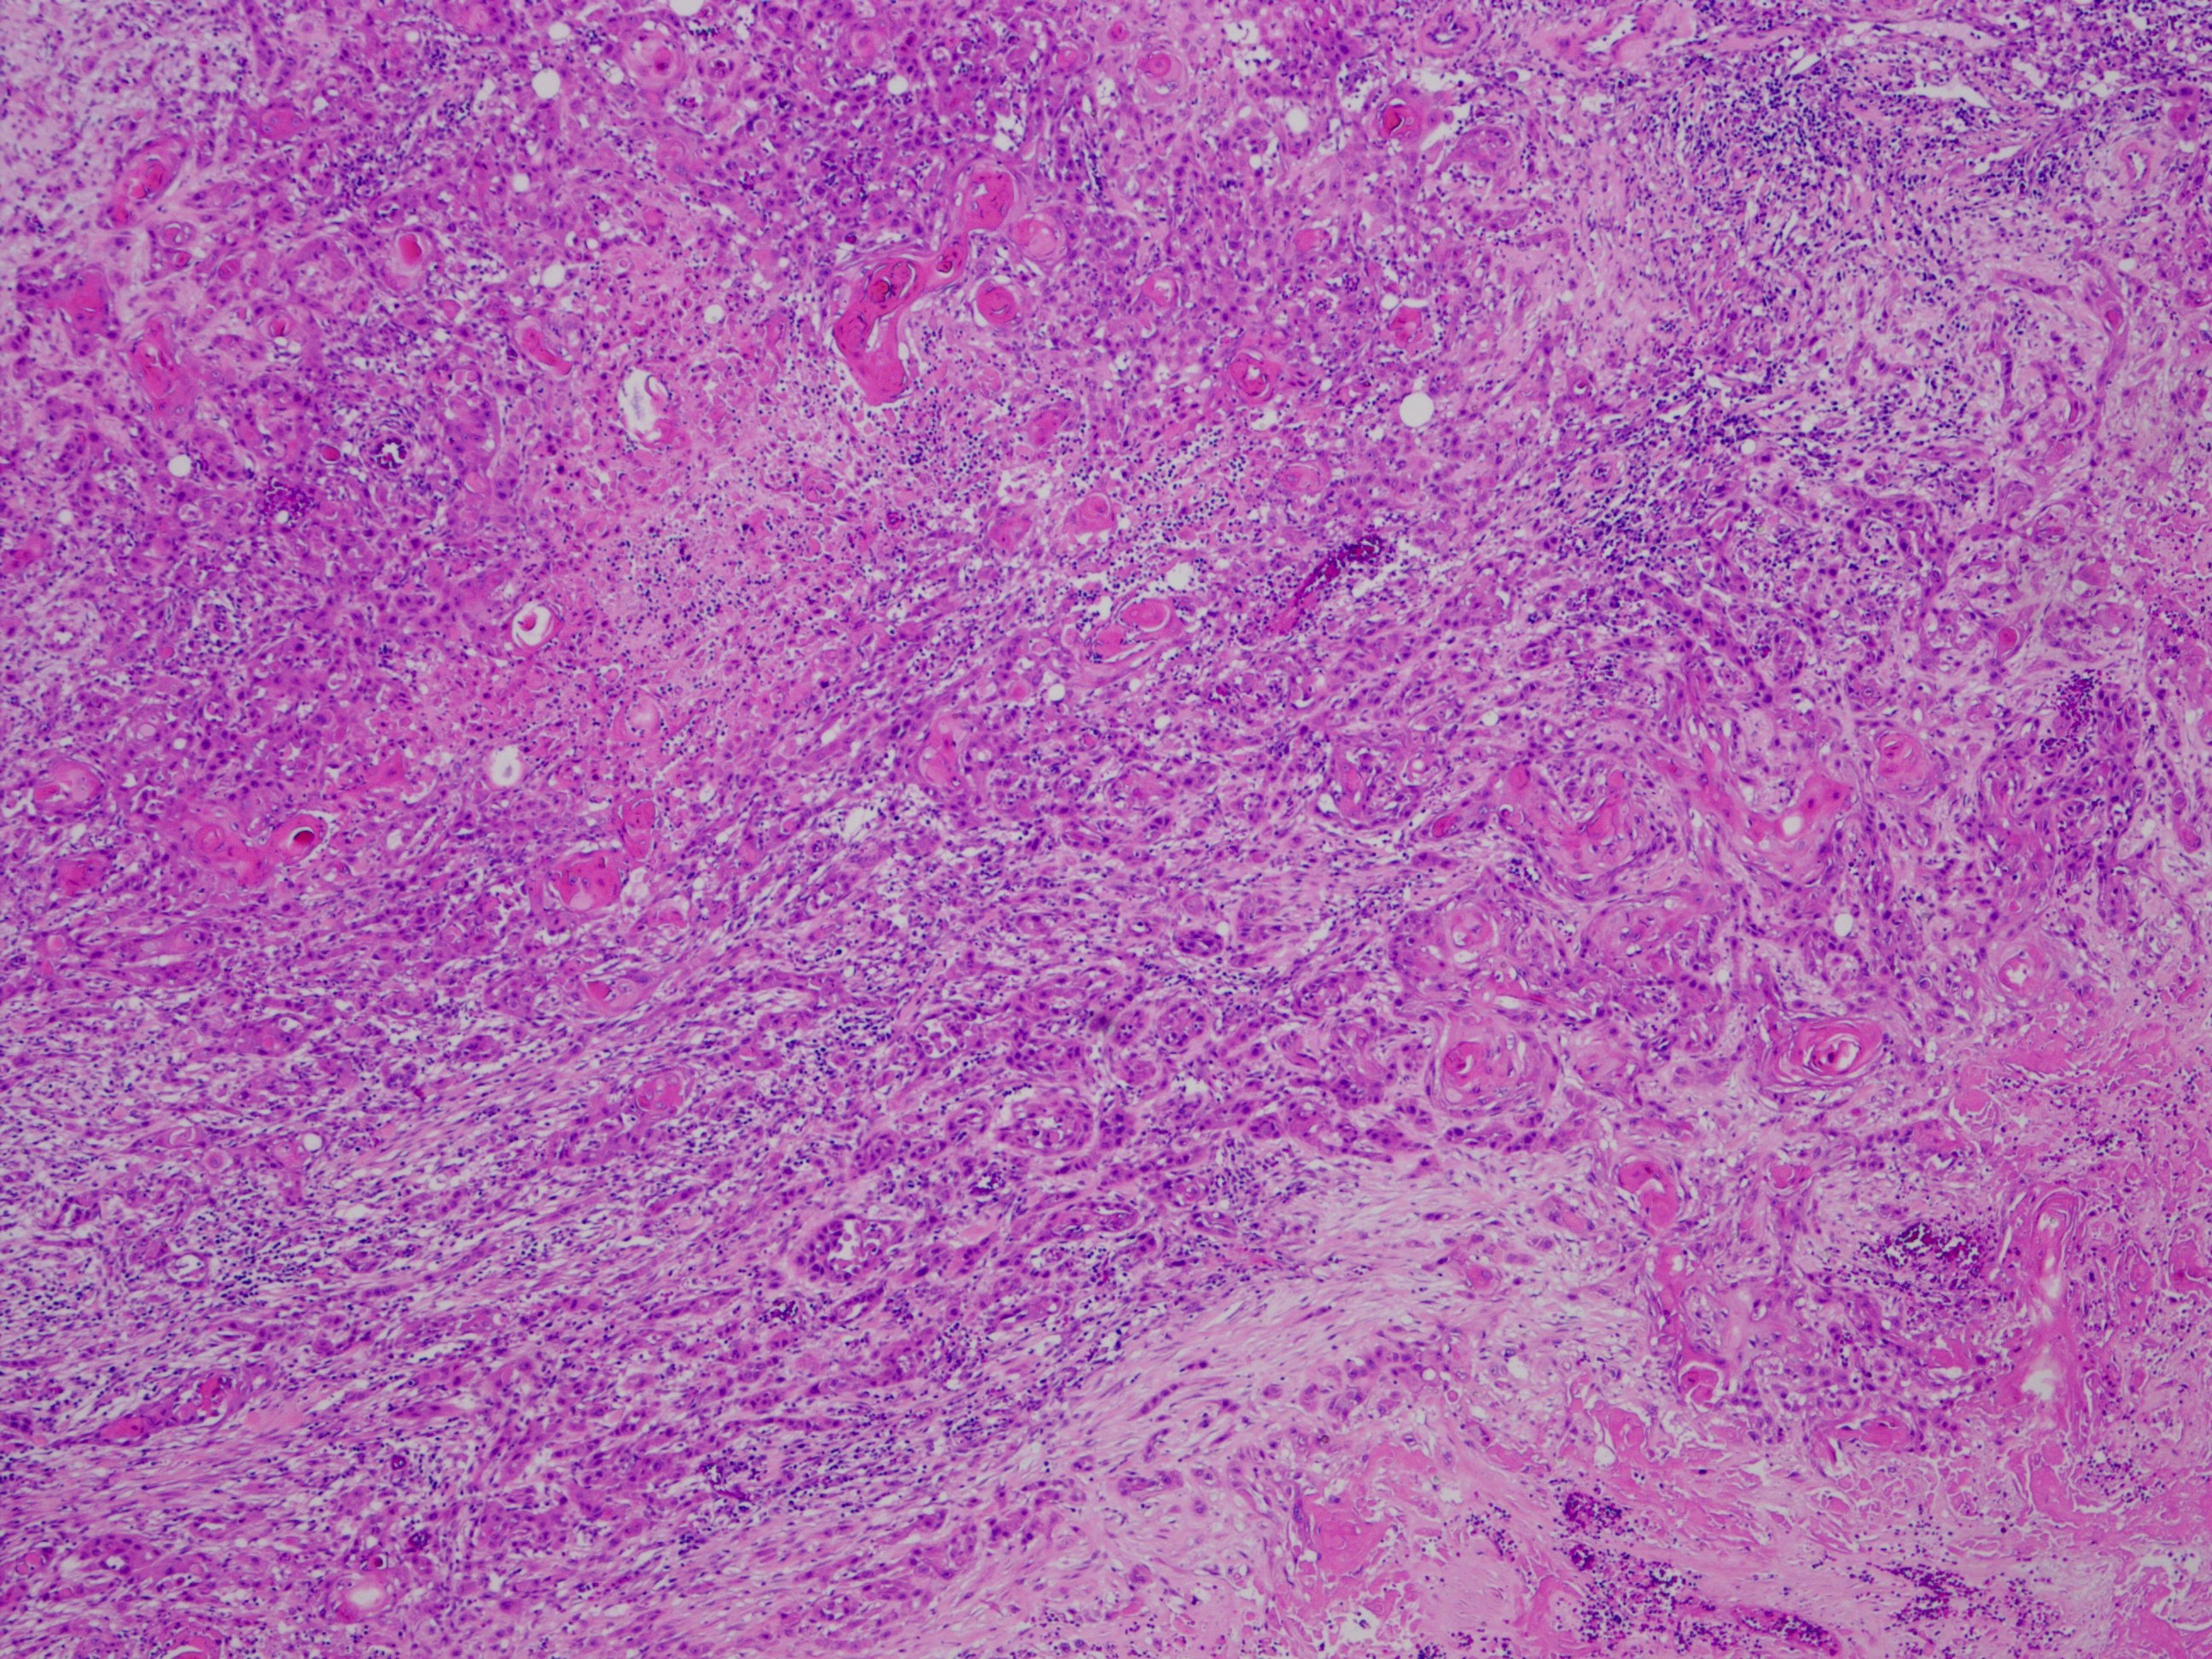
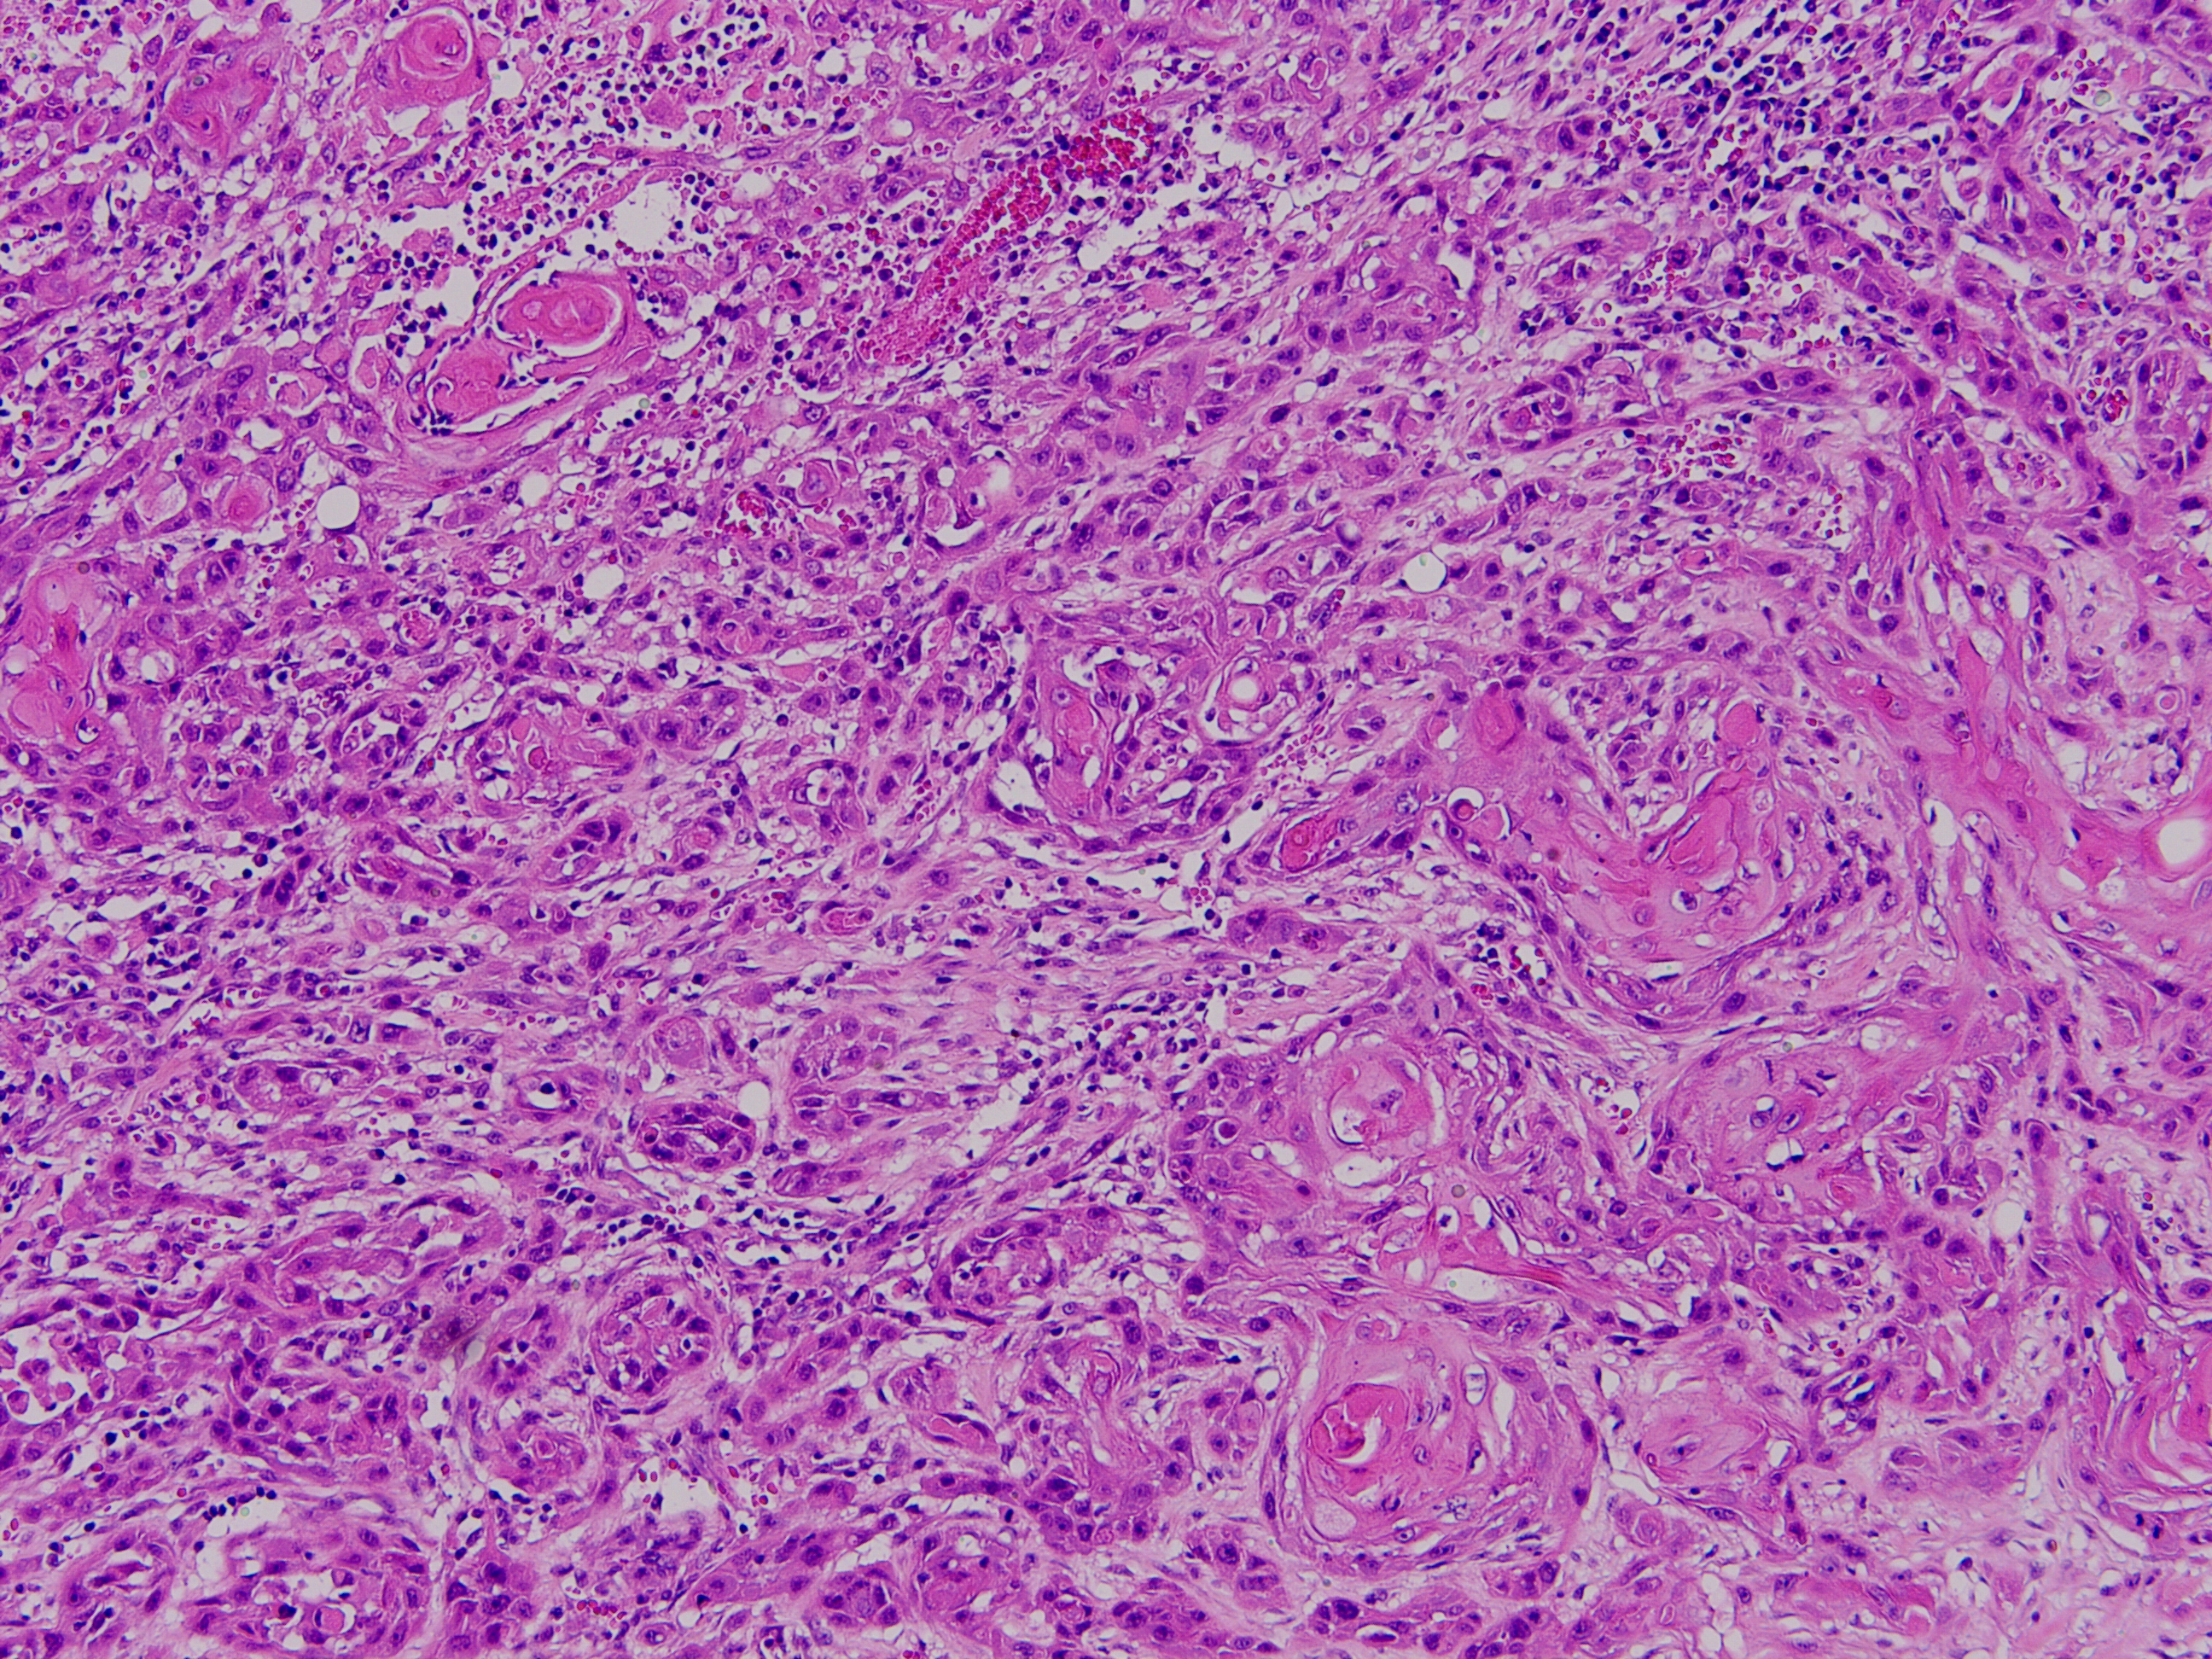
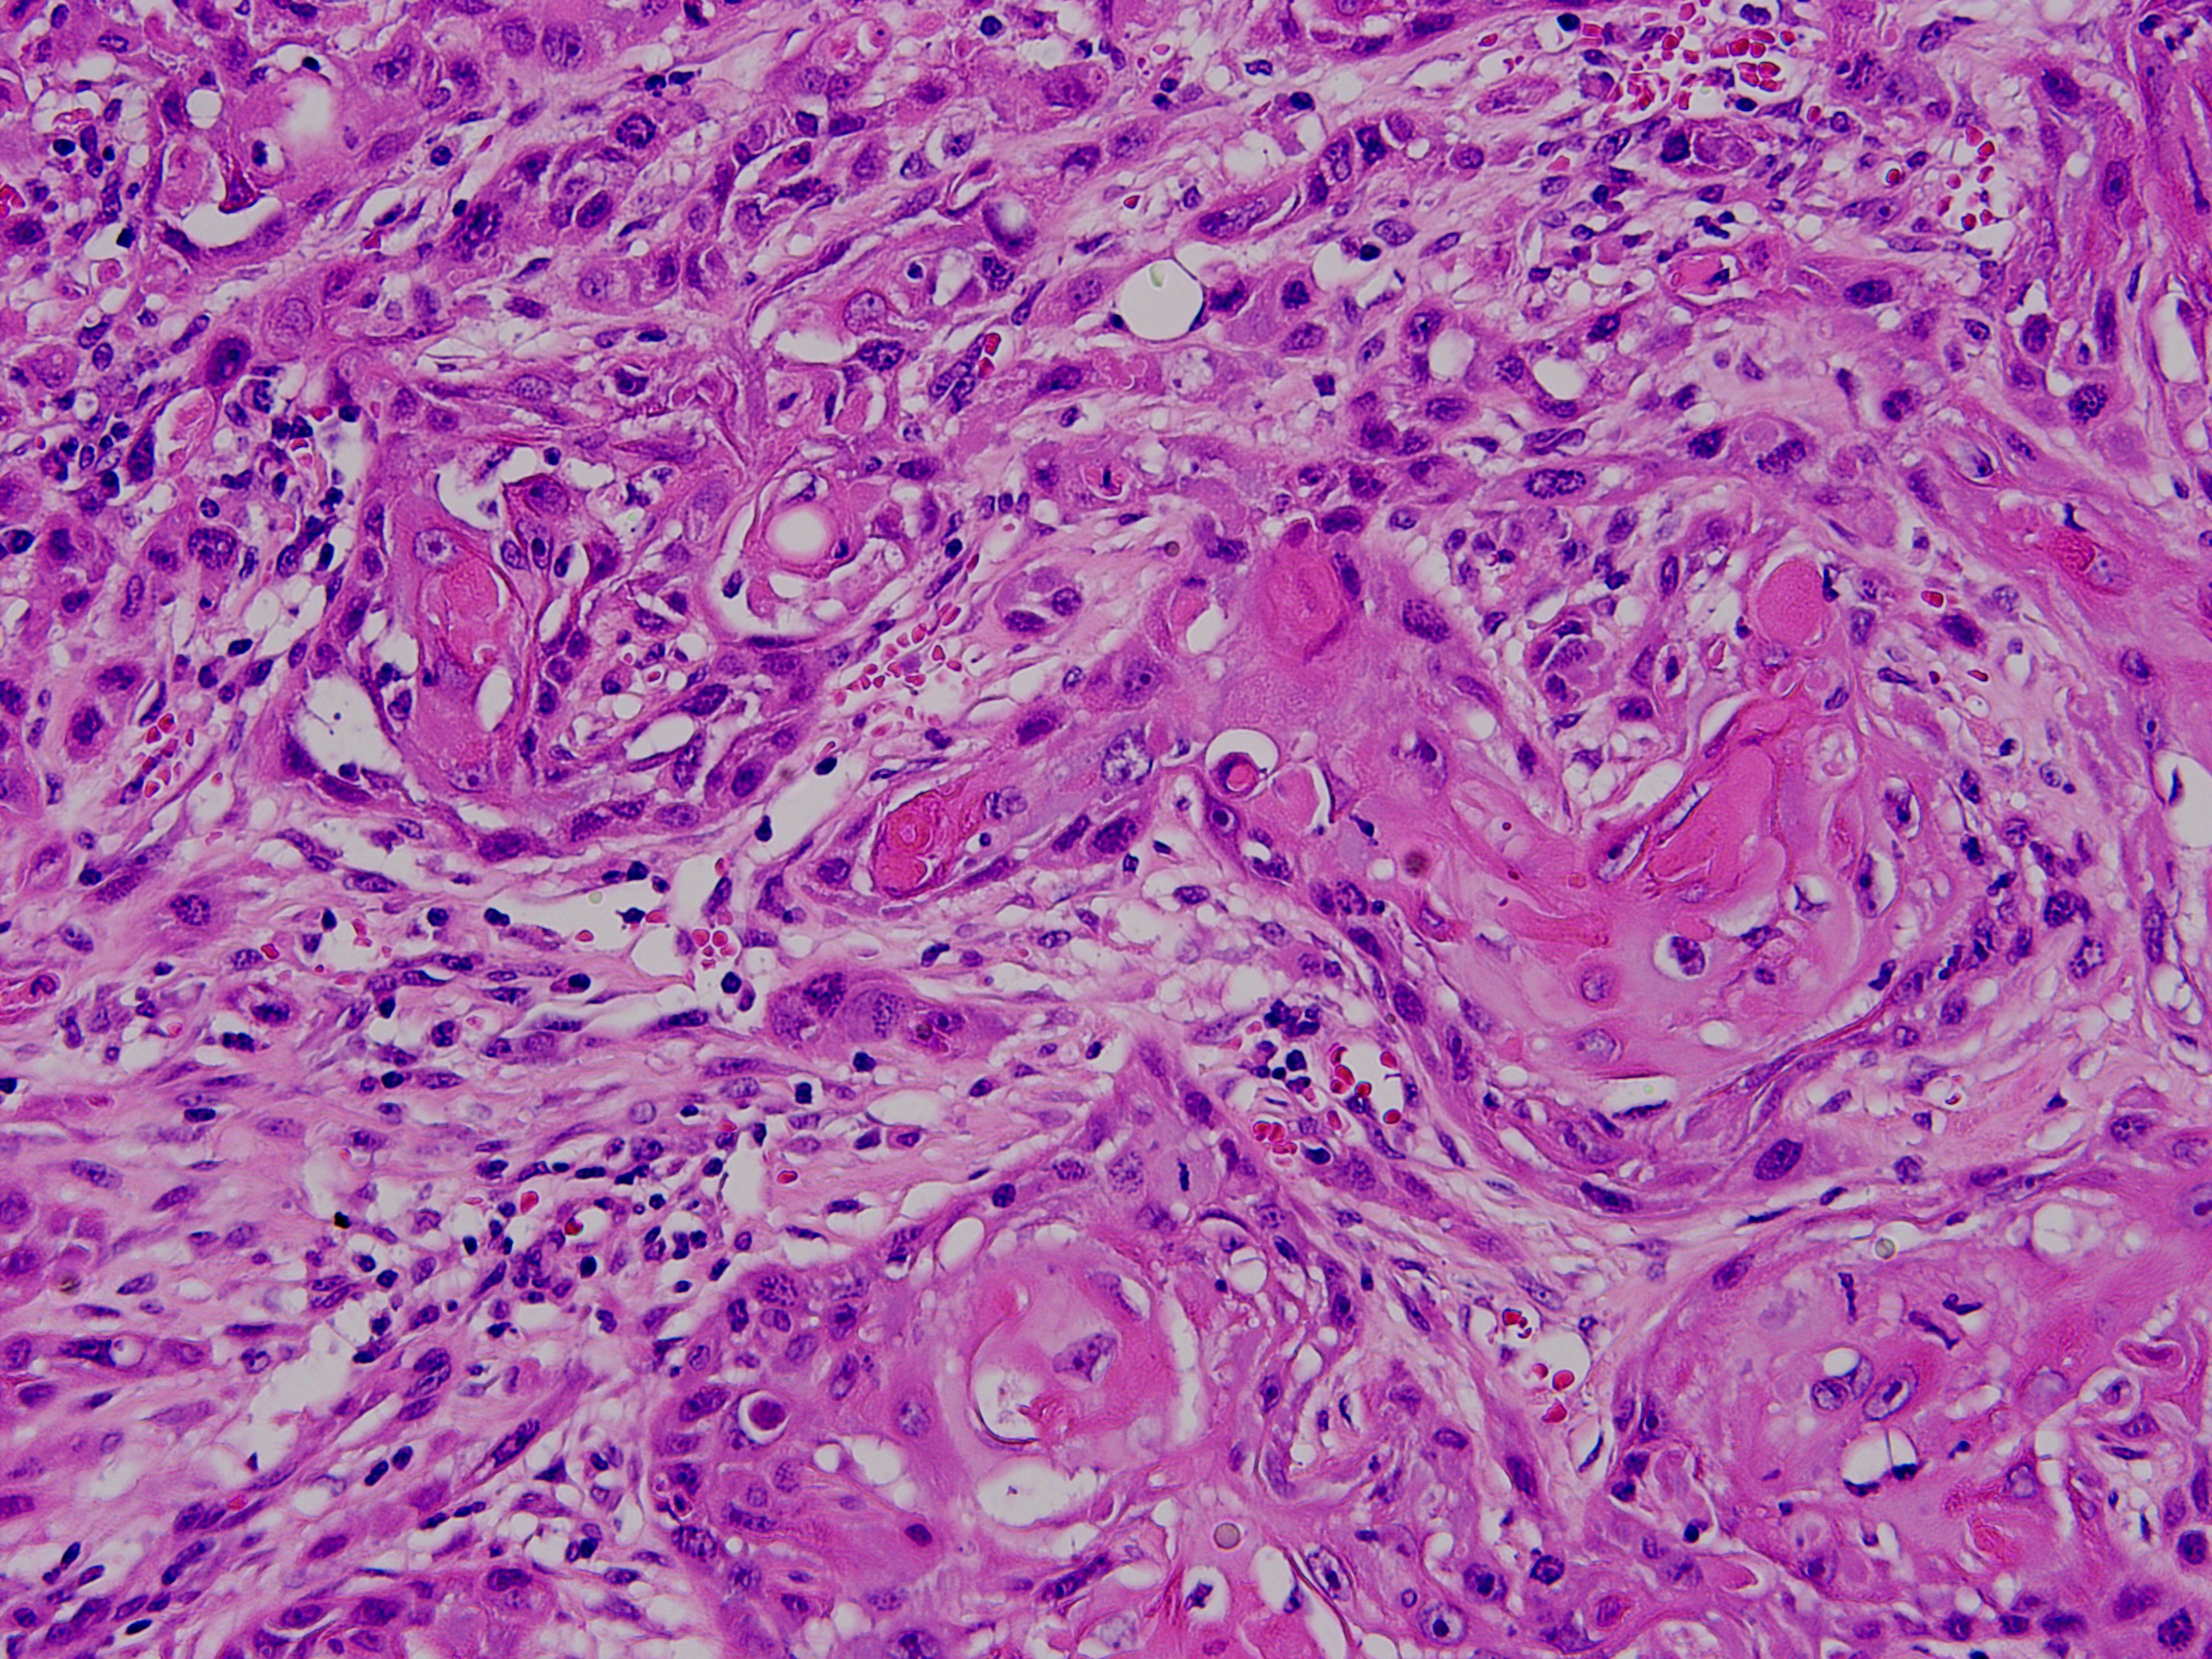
Hematoxylin and eosin section from the oropharynx or palate, with the tumor photographed through the microscope at original magnifications of x40, x100 and x200, in that order.
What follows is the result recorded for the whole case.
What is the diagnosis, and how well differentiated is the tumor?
Squamous cell carcinoma (SCC), poorly differentiated.